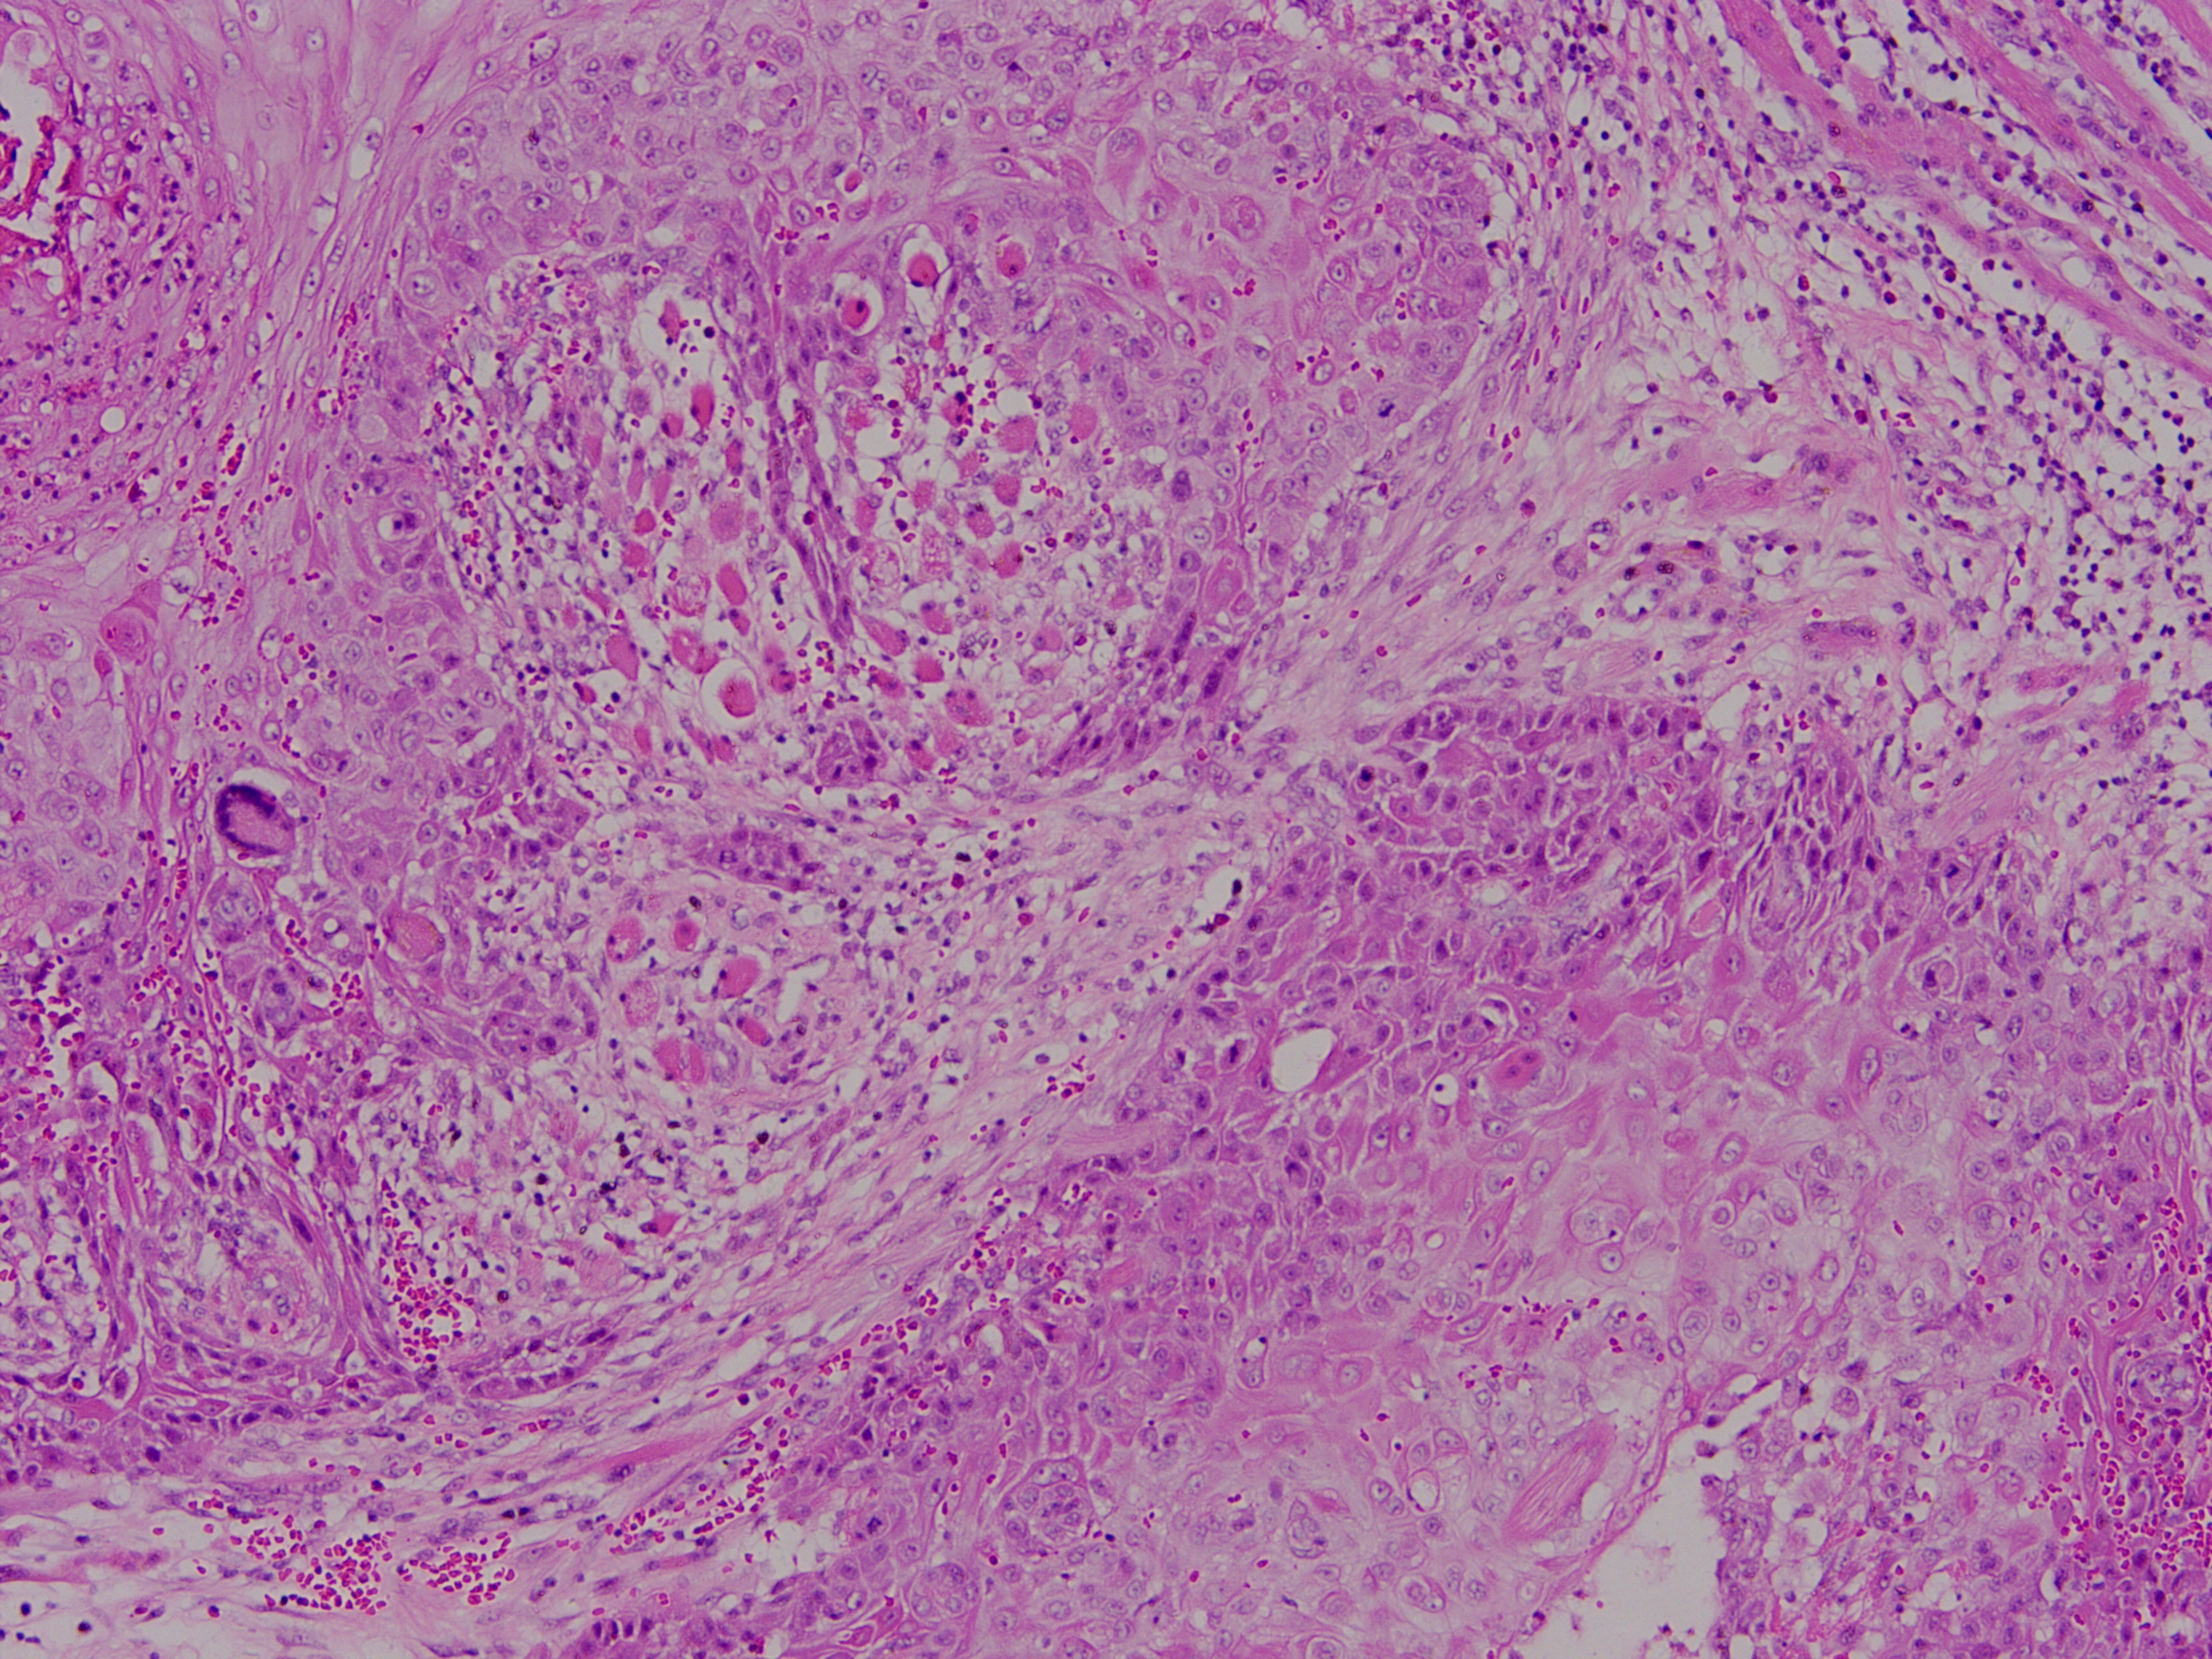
View 1: original magnification ×100.
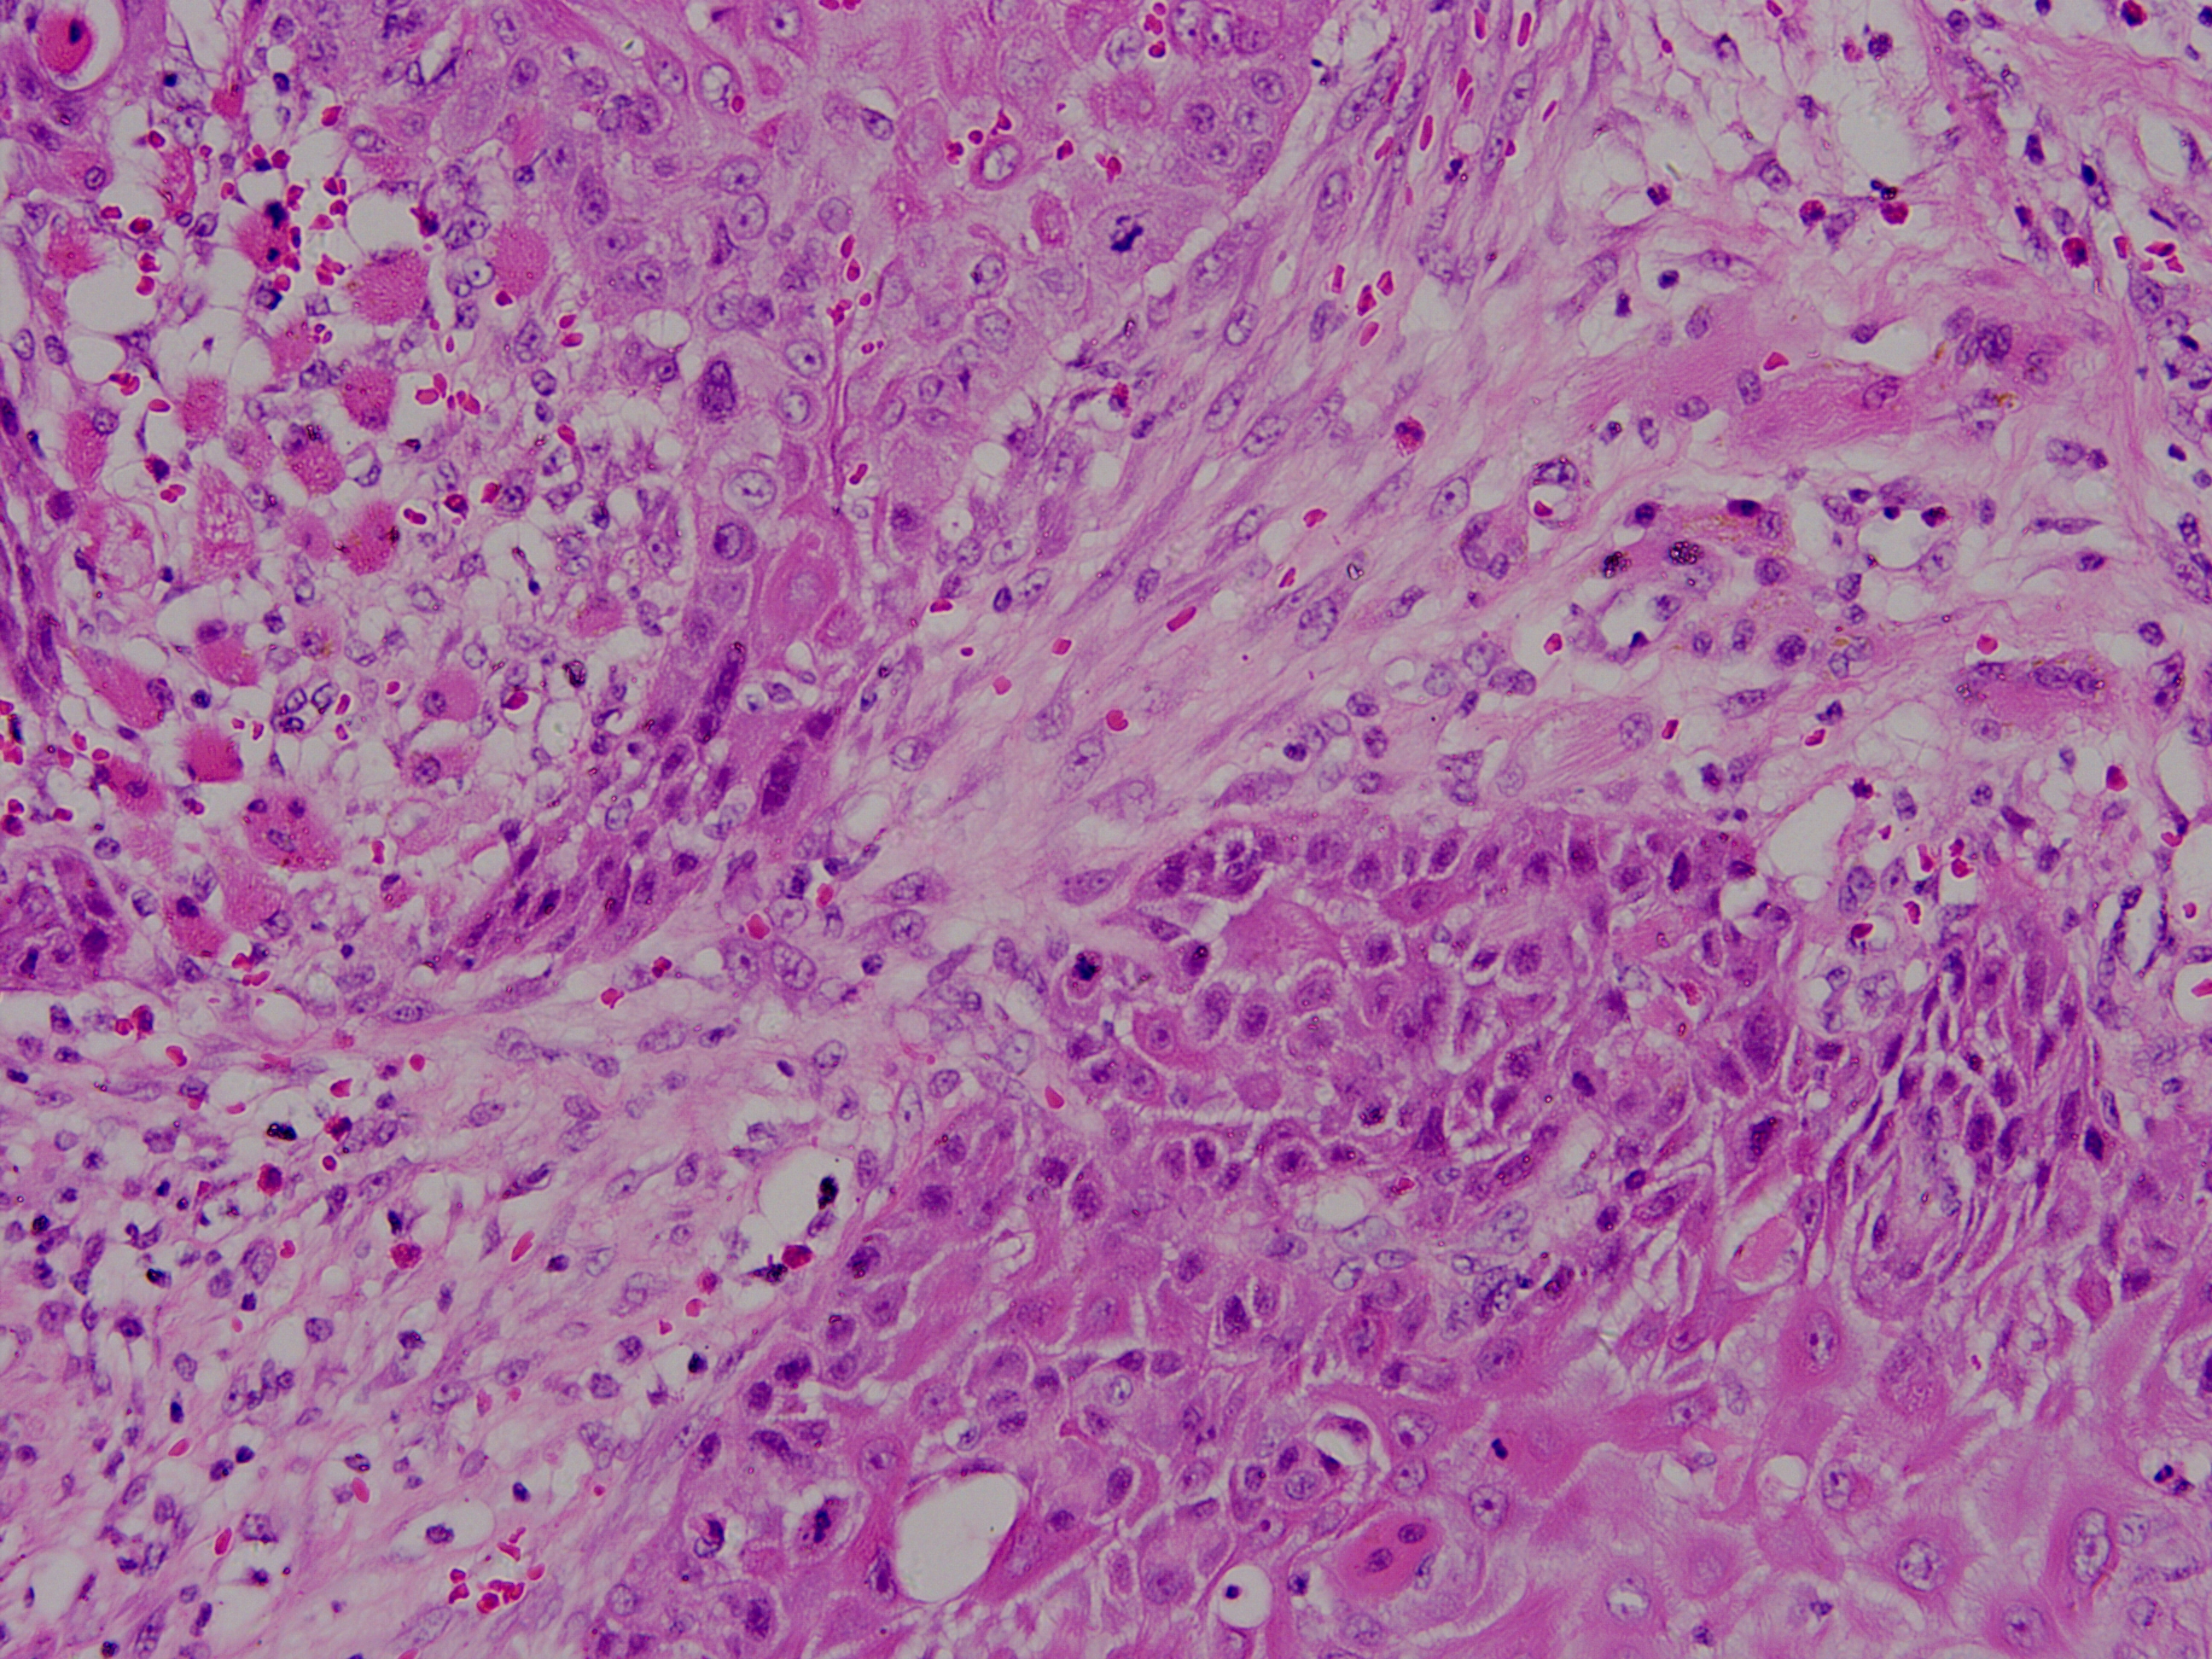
View 2: original magnification ×200.
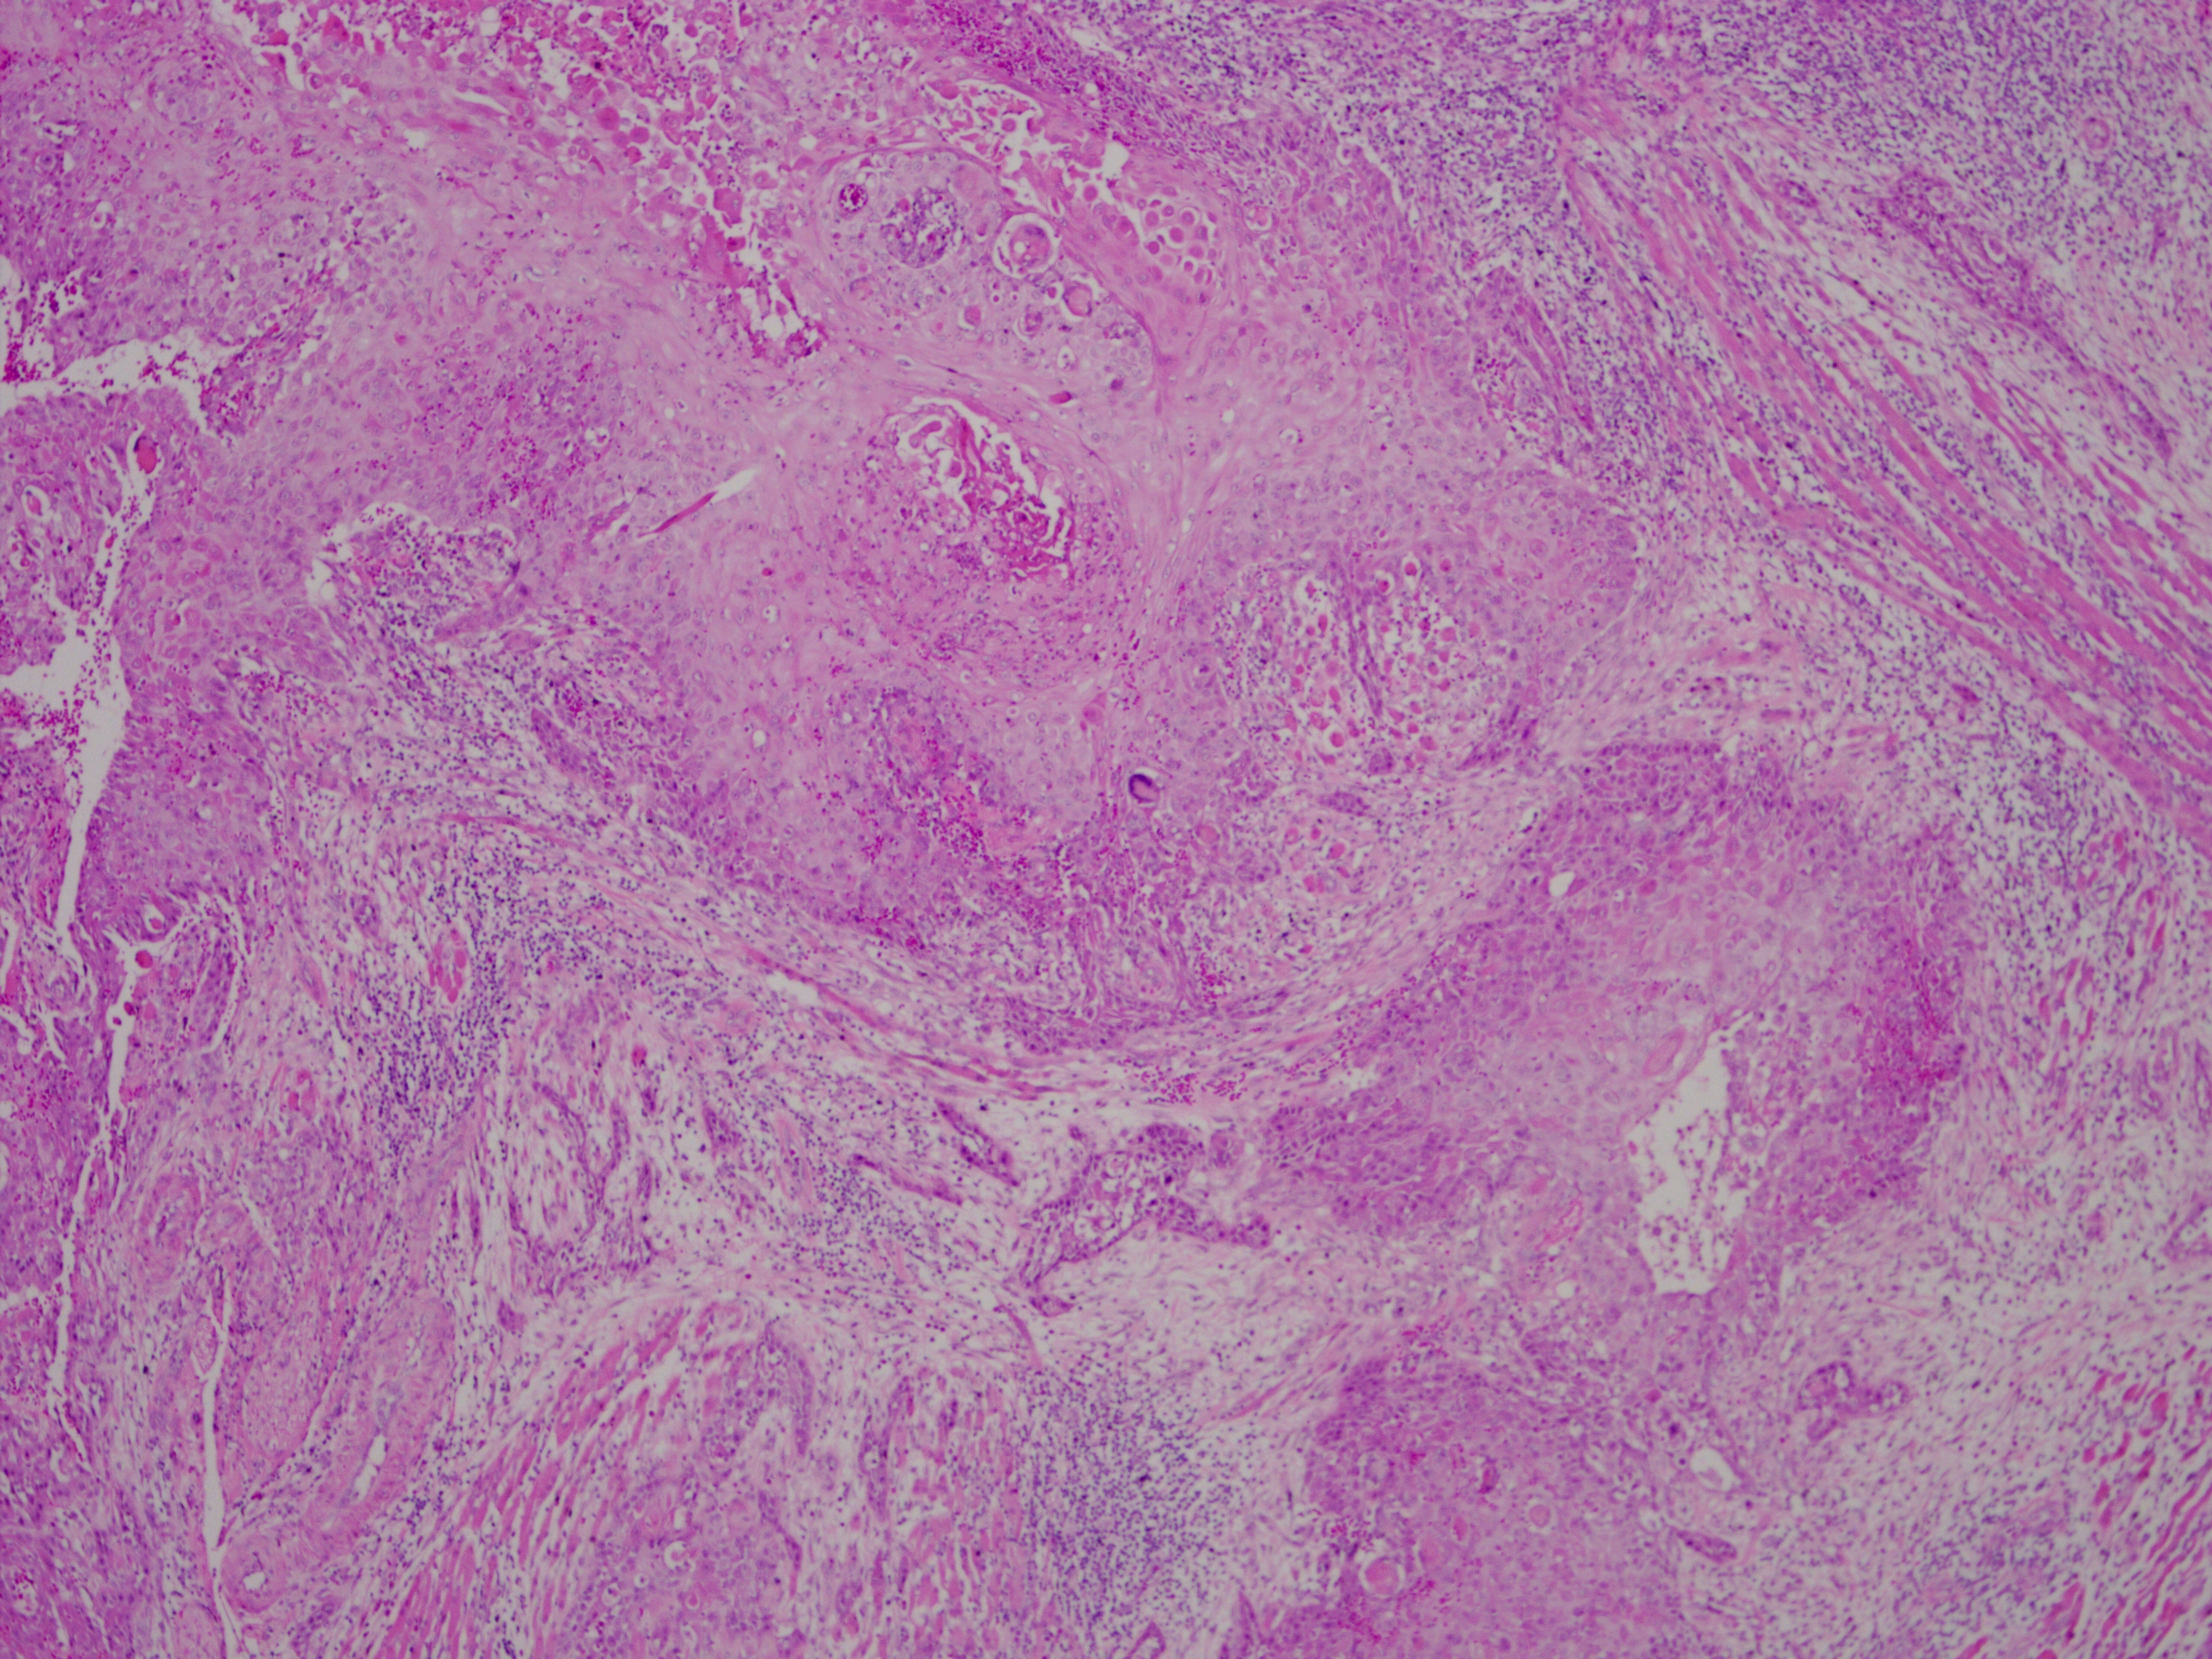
View 3: original magnification ×40.
Histology of a lesion of the tongue (H&E). The pathologist photographed the core of the tumor.
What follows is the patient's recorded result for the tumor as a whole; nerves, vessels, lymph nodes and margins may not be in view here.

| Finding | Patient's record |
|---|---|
| Diagnosis | squamous cell carcinoma |
| Differentiation | moderately differentiated |
| Perineural invasion | not recorded |
| Vascular invasion | not recorded |
| Metastasis to head and neck lymph nodes | not recorded |
| Resection margin | negative |